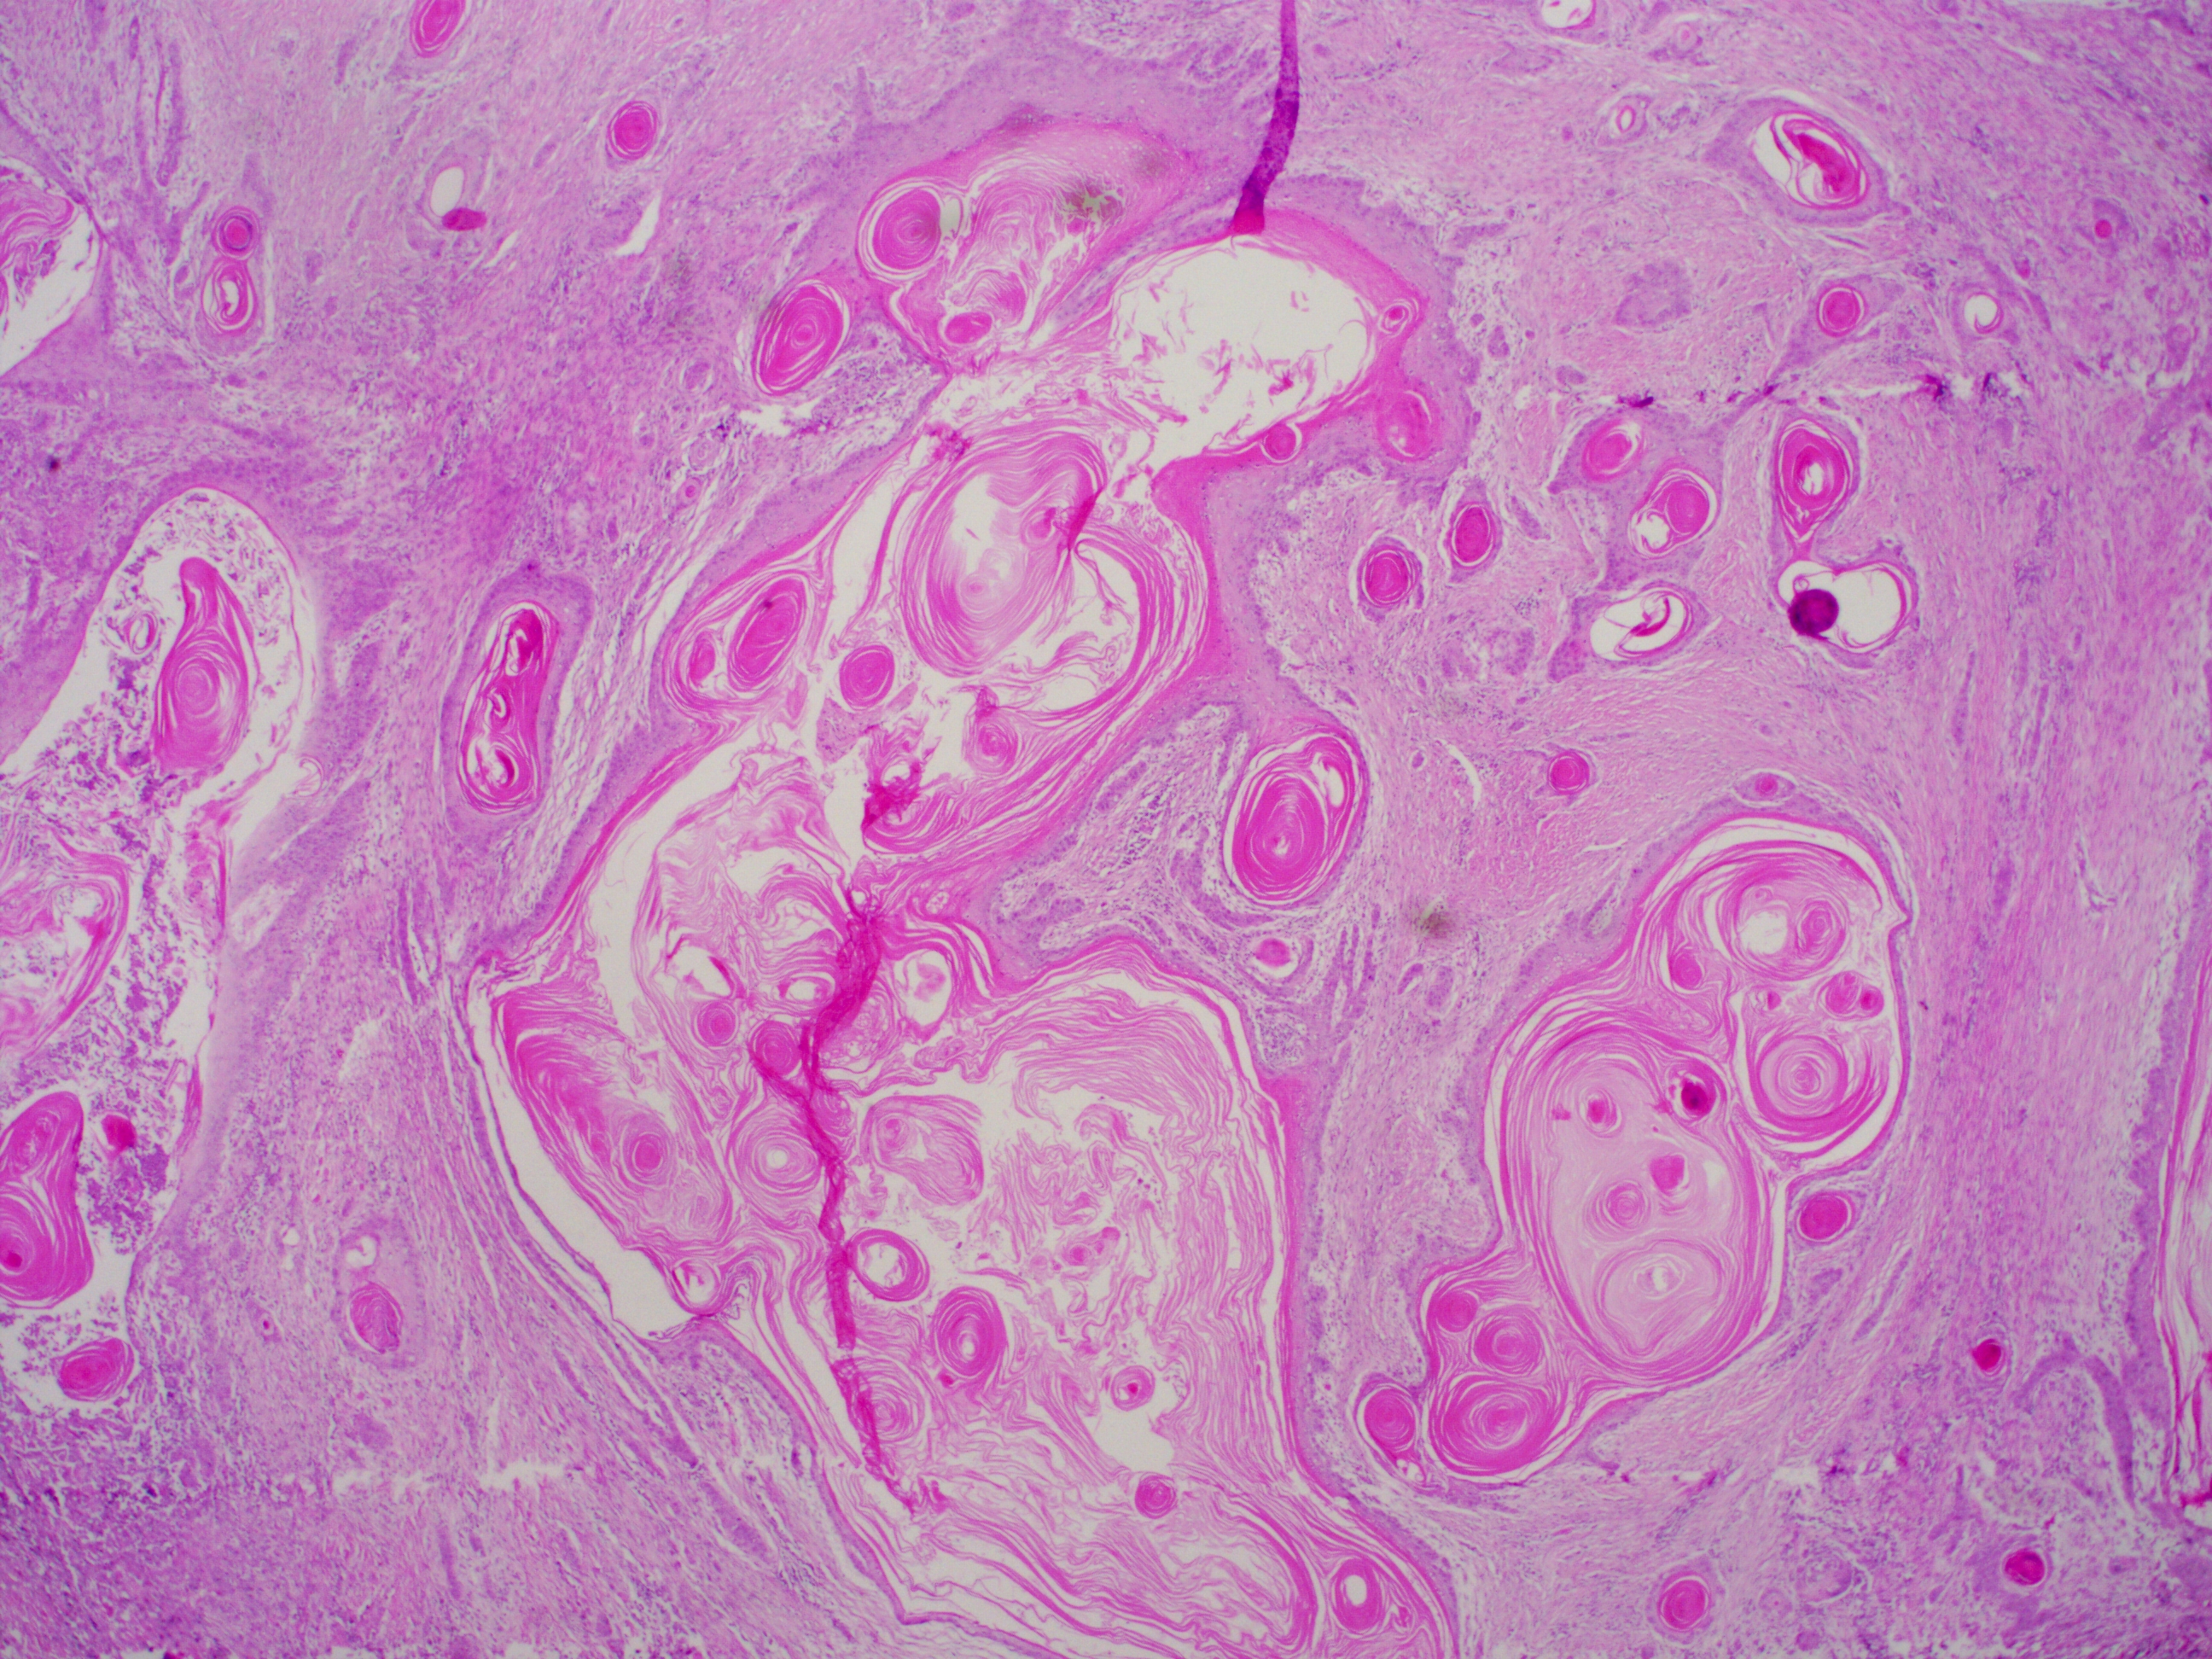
Image 1: H&E stain, original magnification ×20.
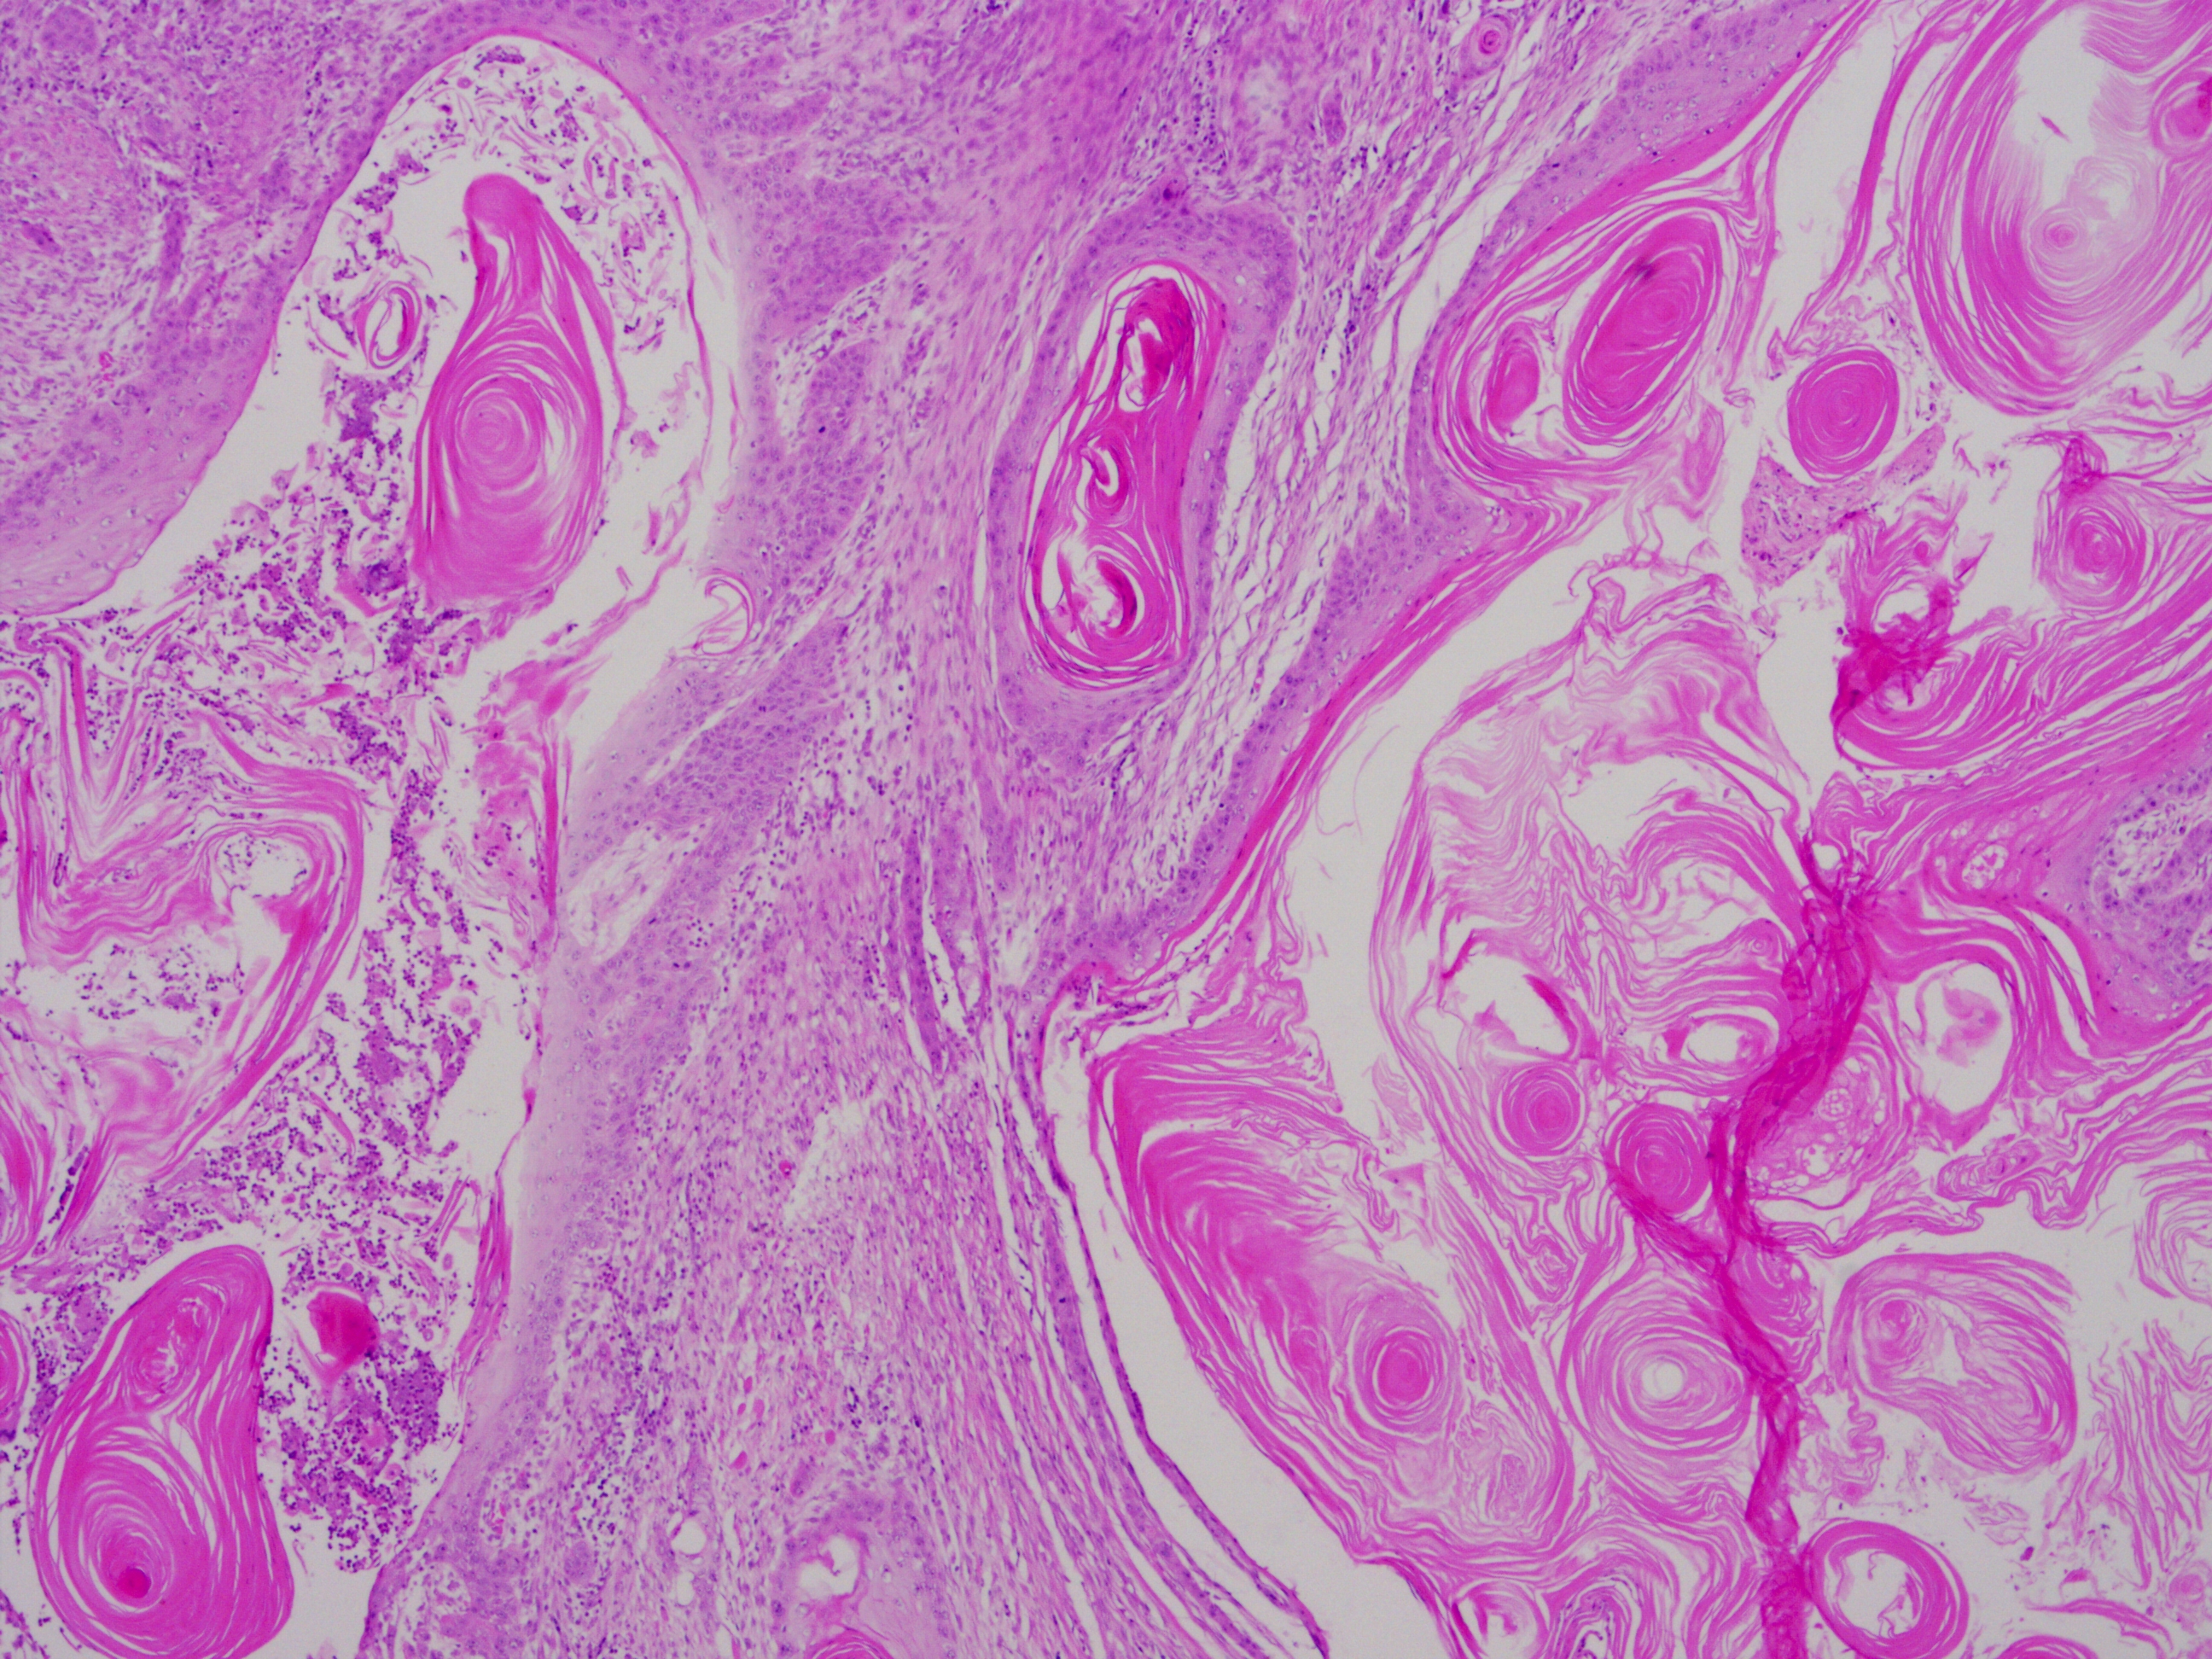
Image 2: H&E stain, original magnification ×40.
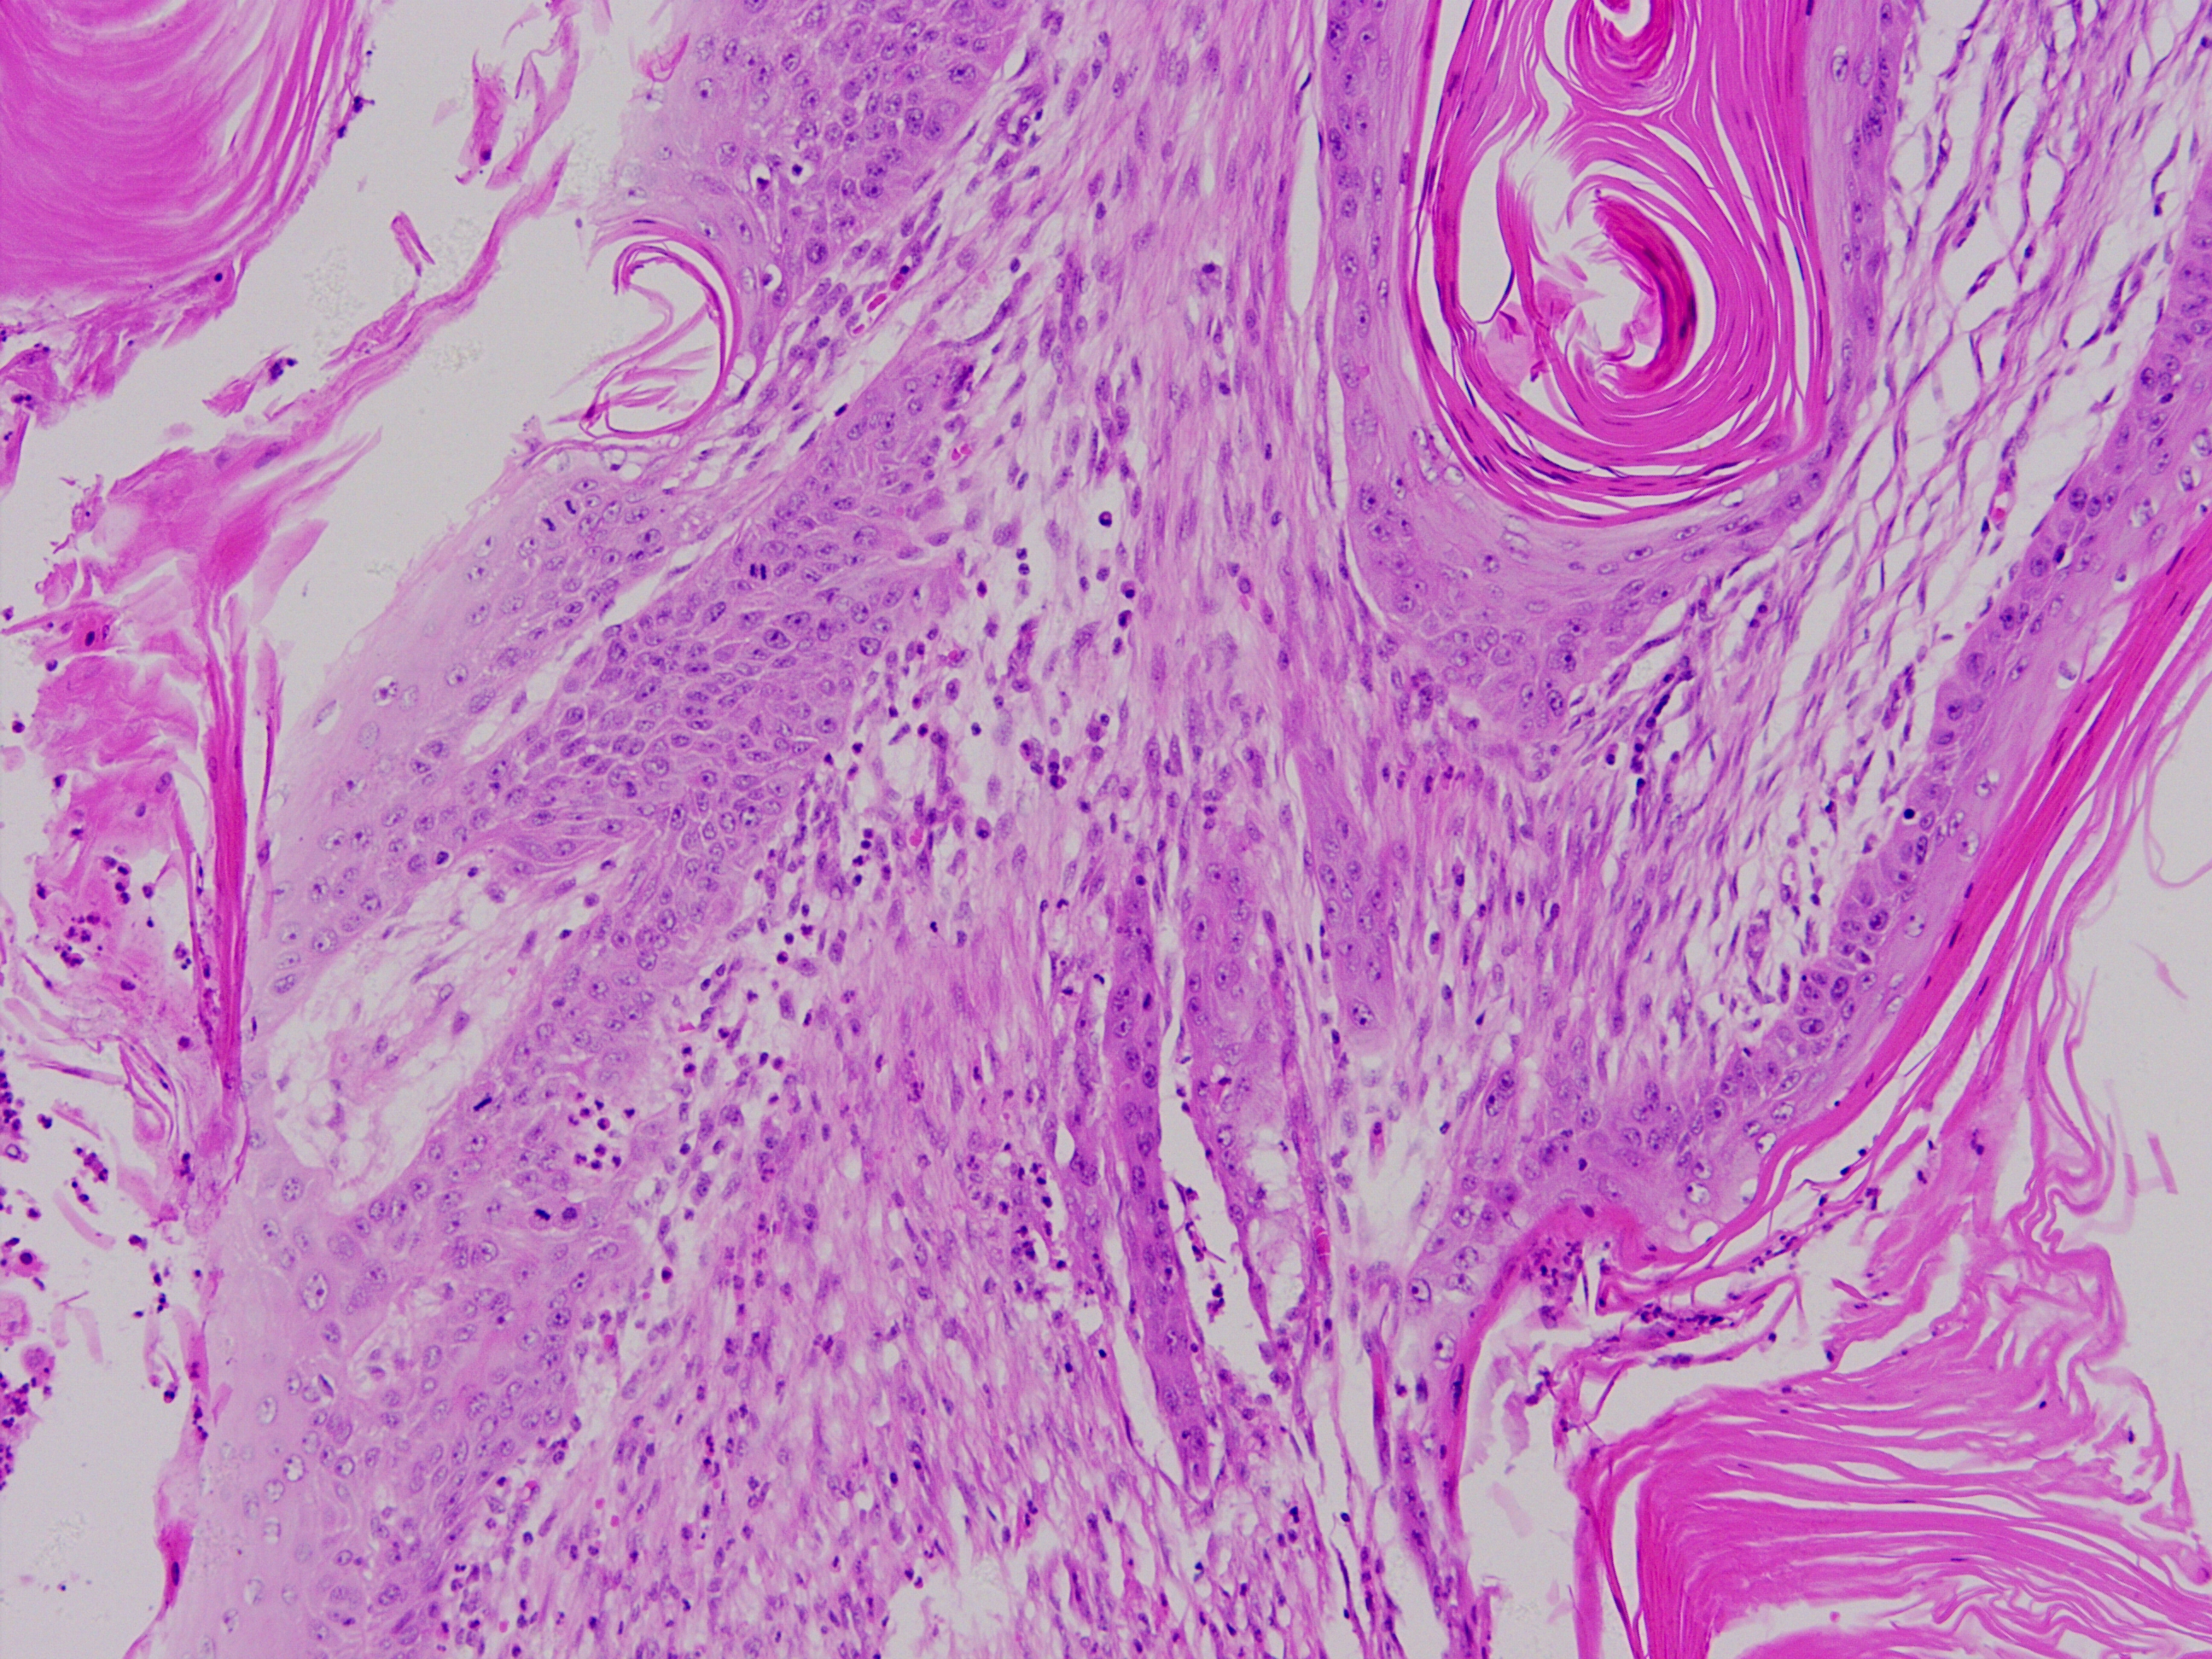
Image 3: H&E stain, original magnification ×100.
H&E section from the gingiva or jaw showing the lesion.
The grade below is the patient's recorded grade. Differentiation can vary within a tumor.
The diagnosis is moderately differentiated squamous cell carcinoma (G2).